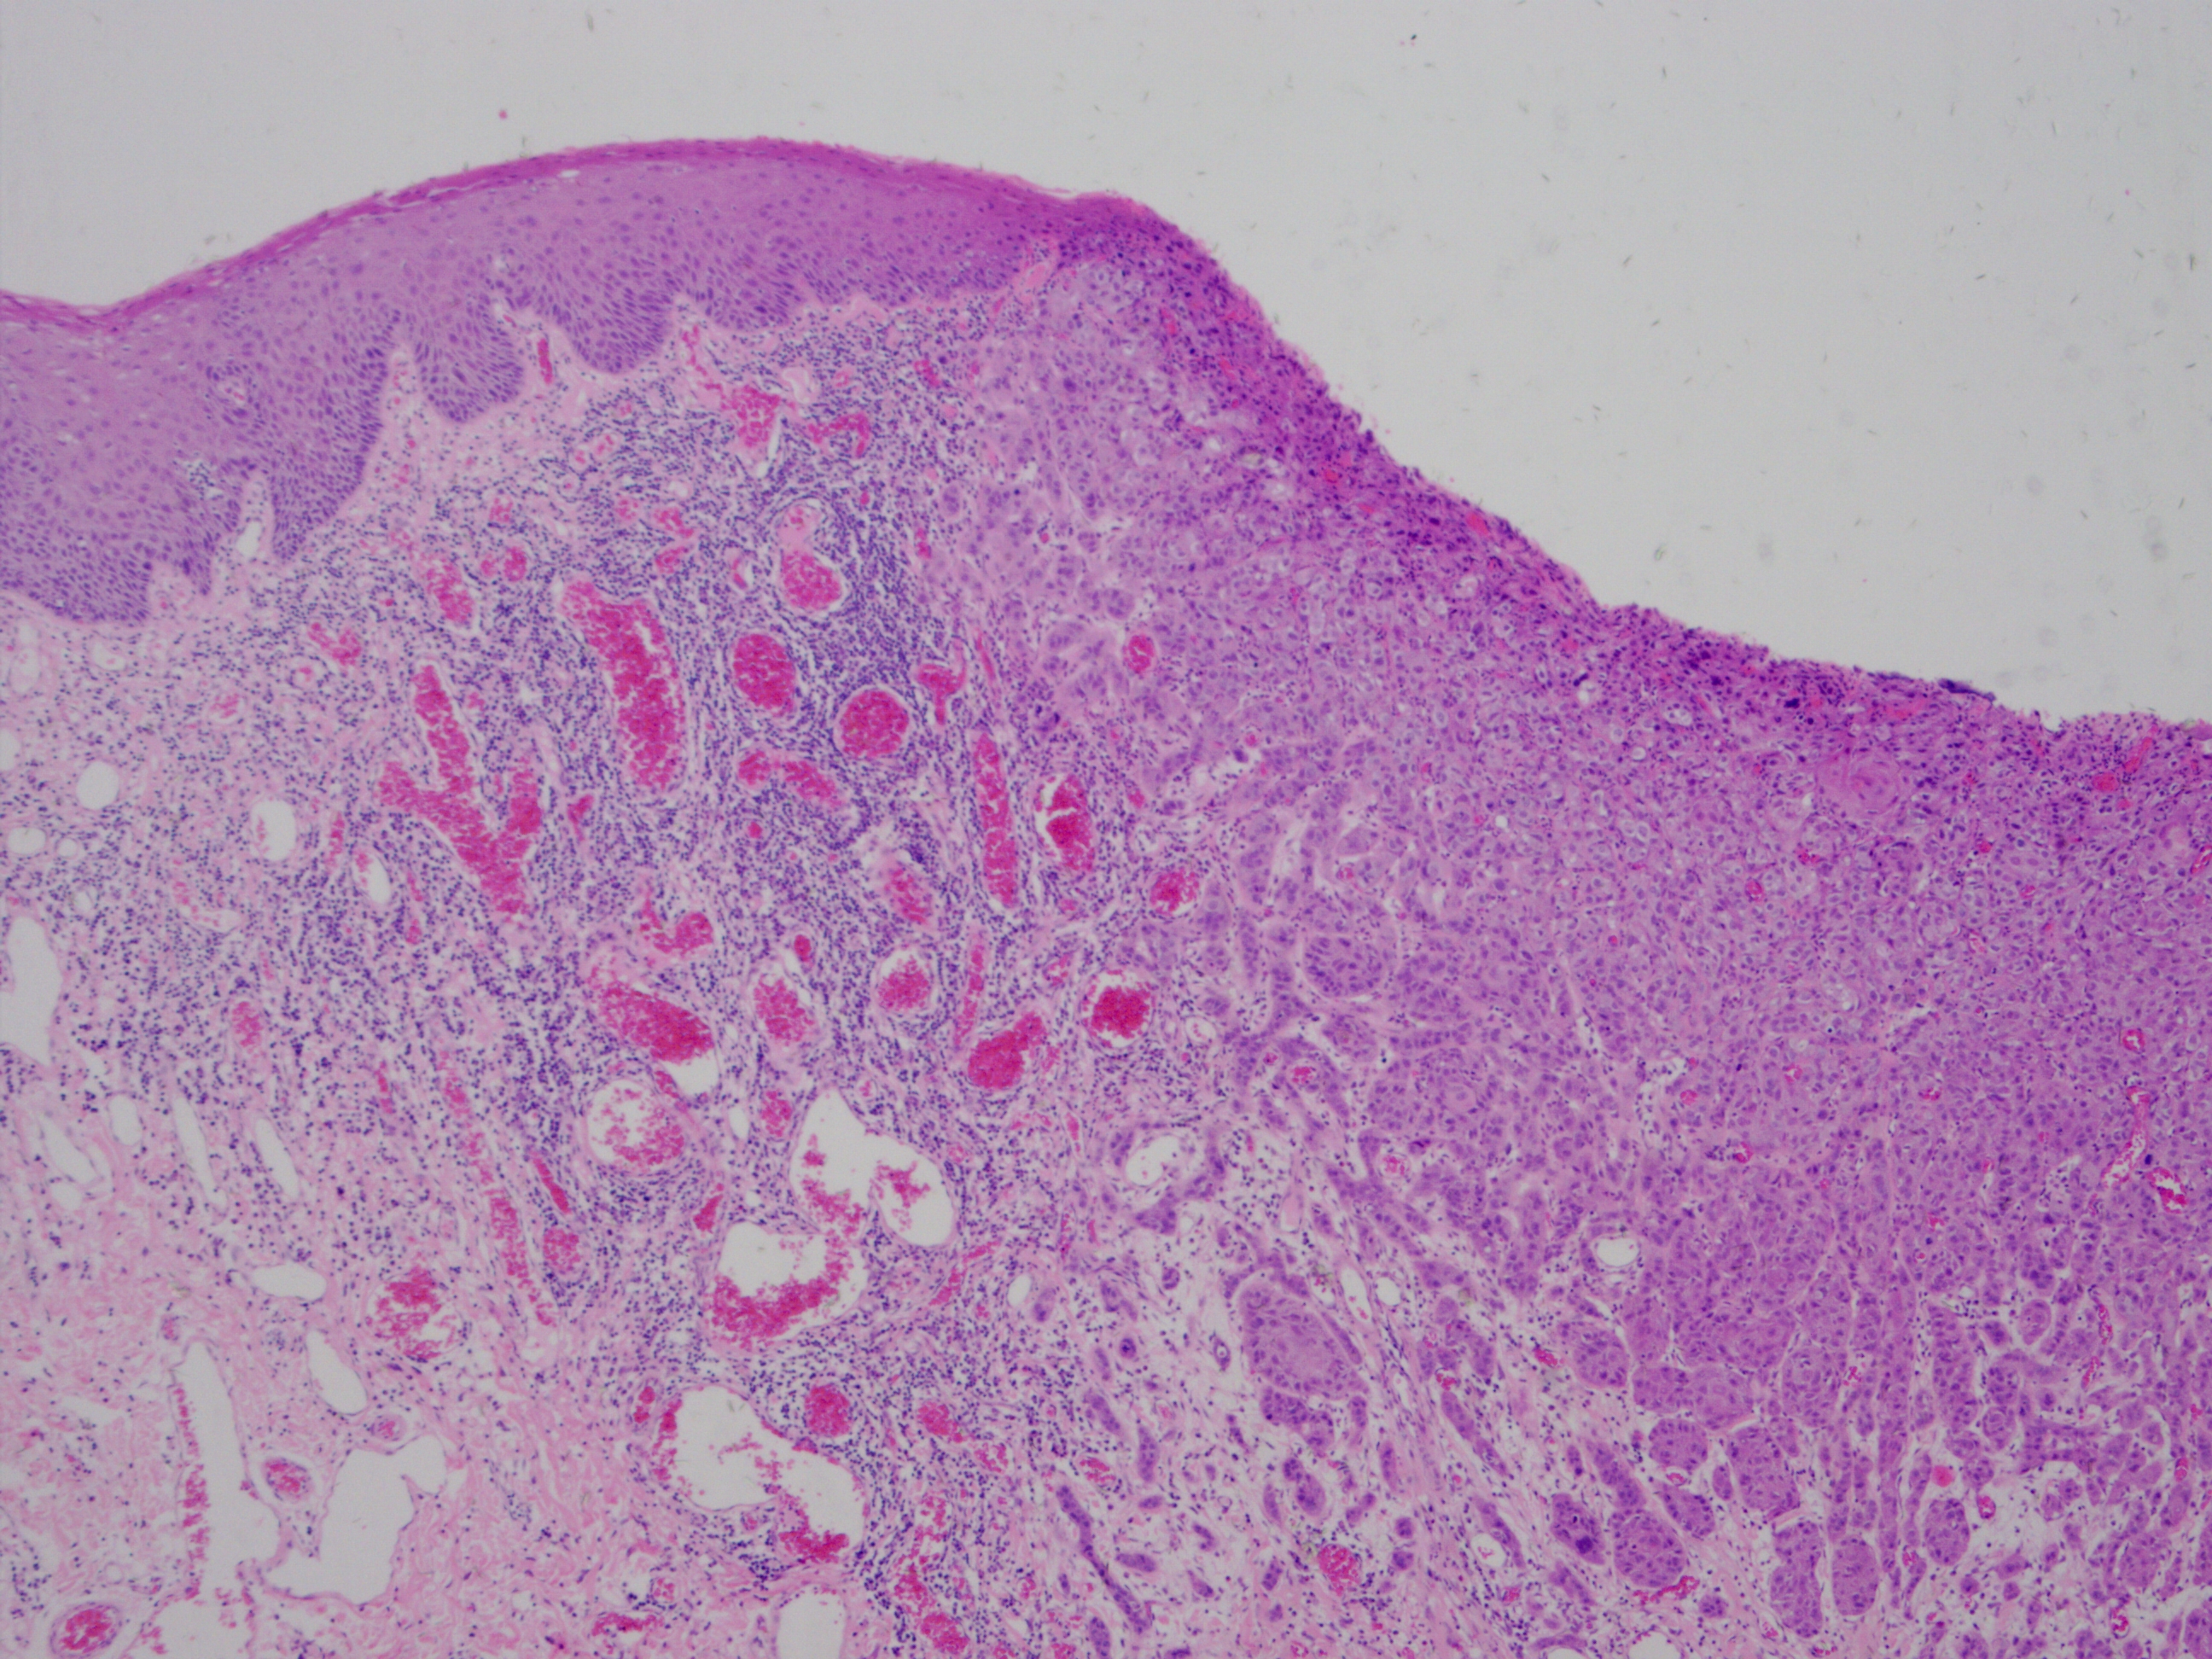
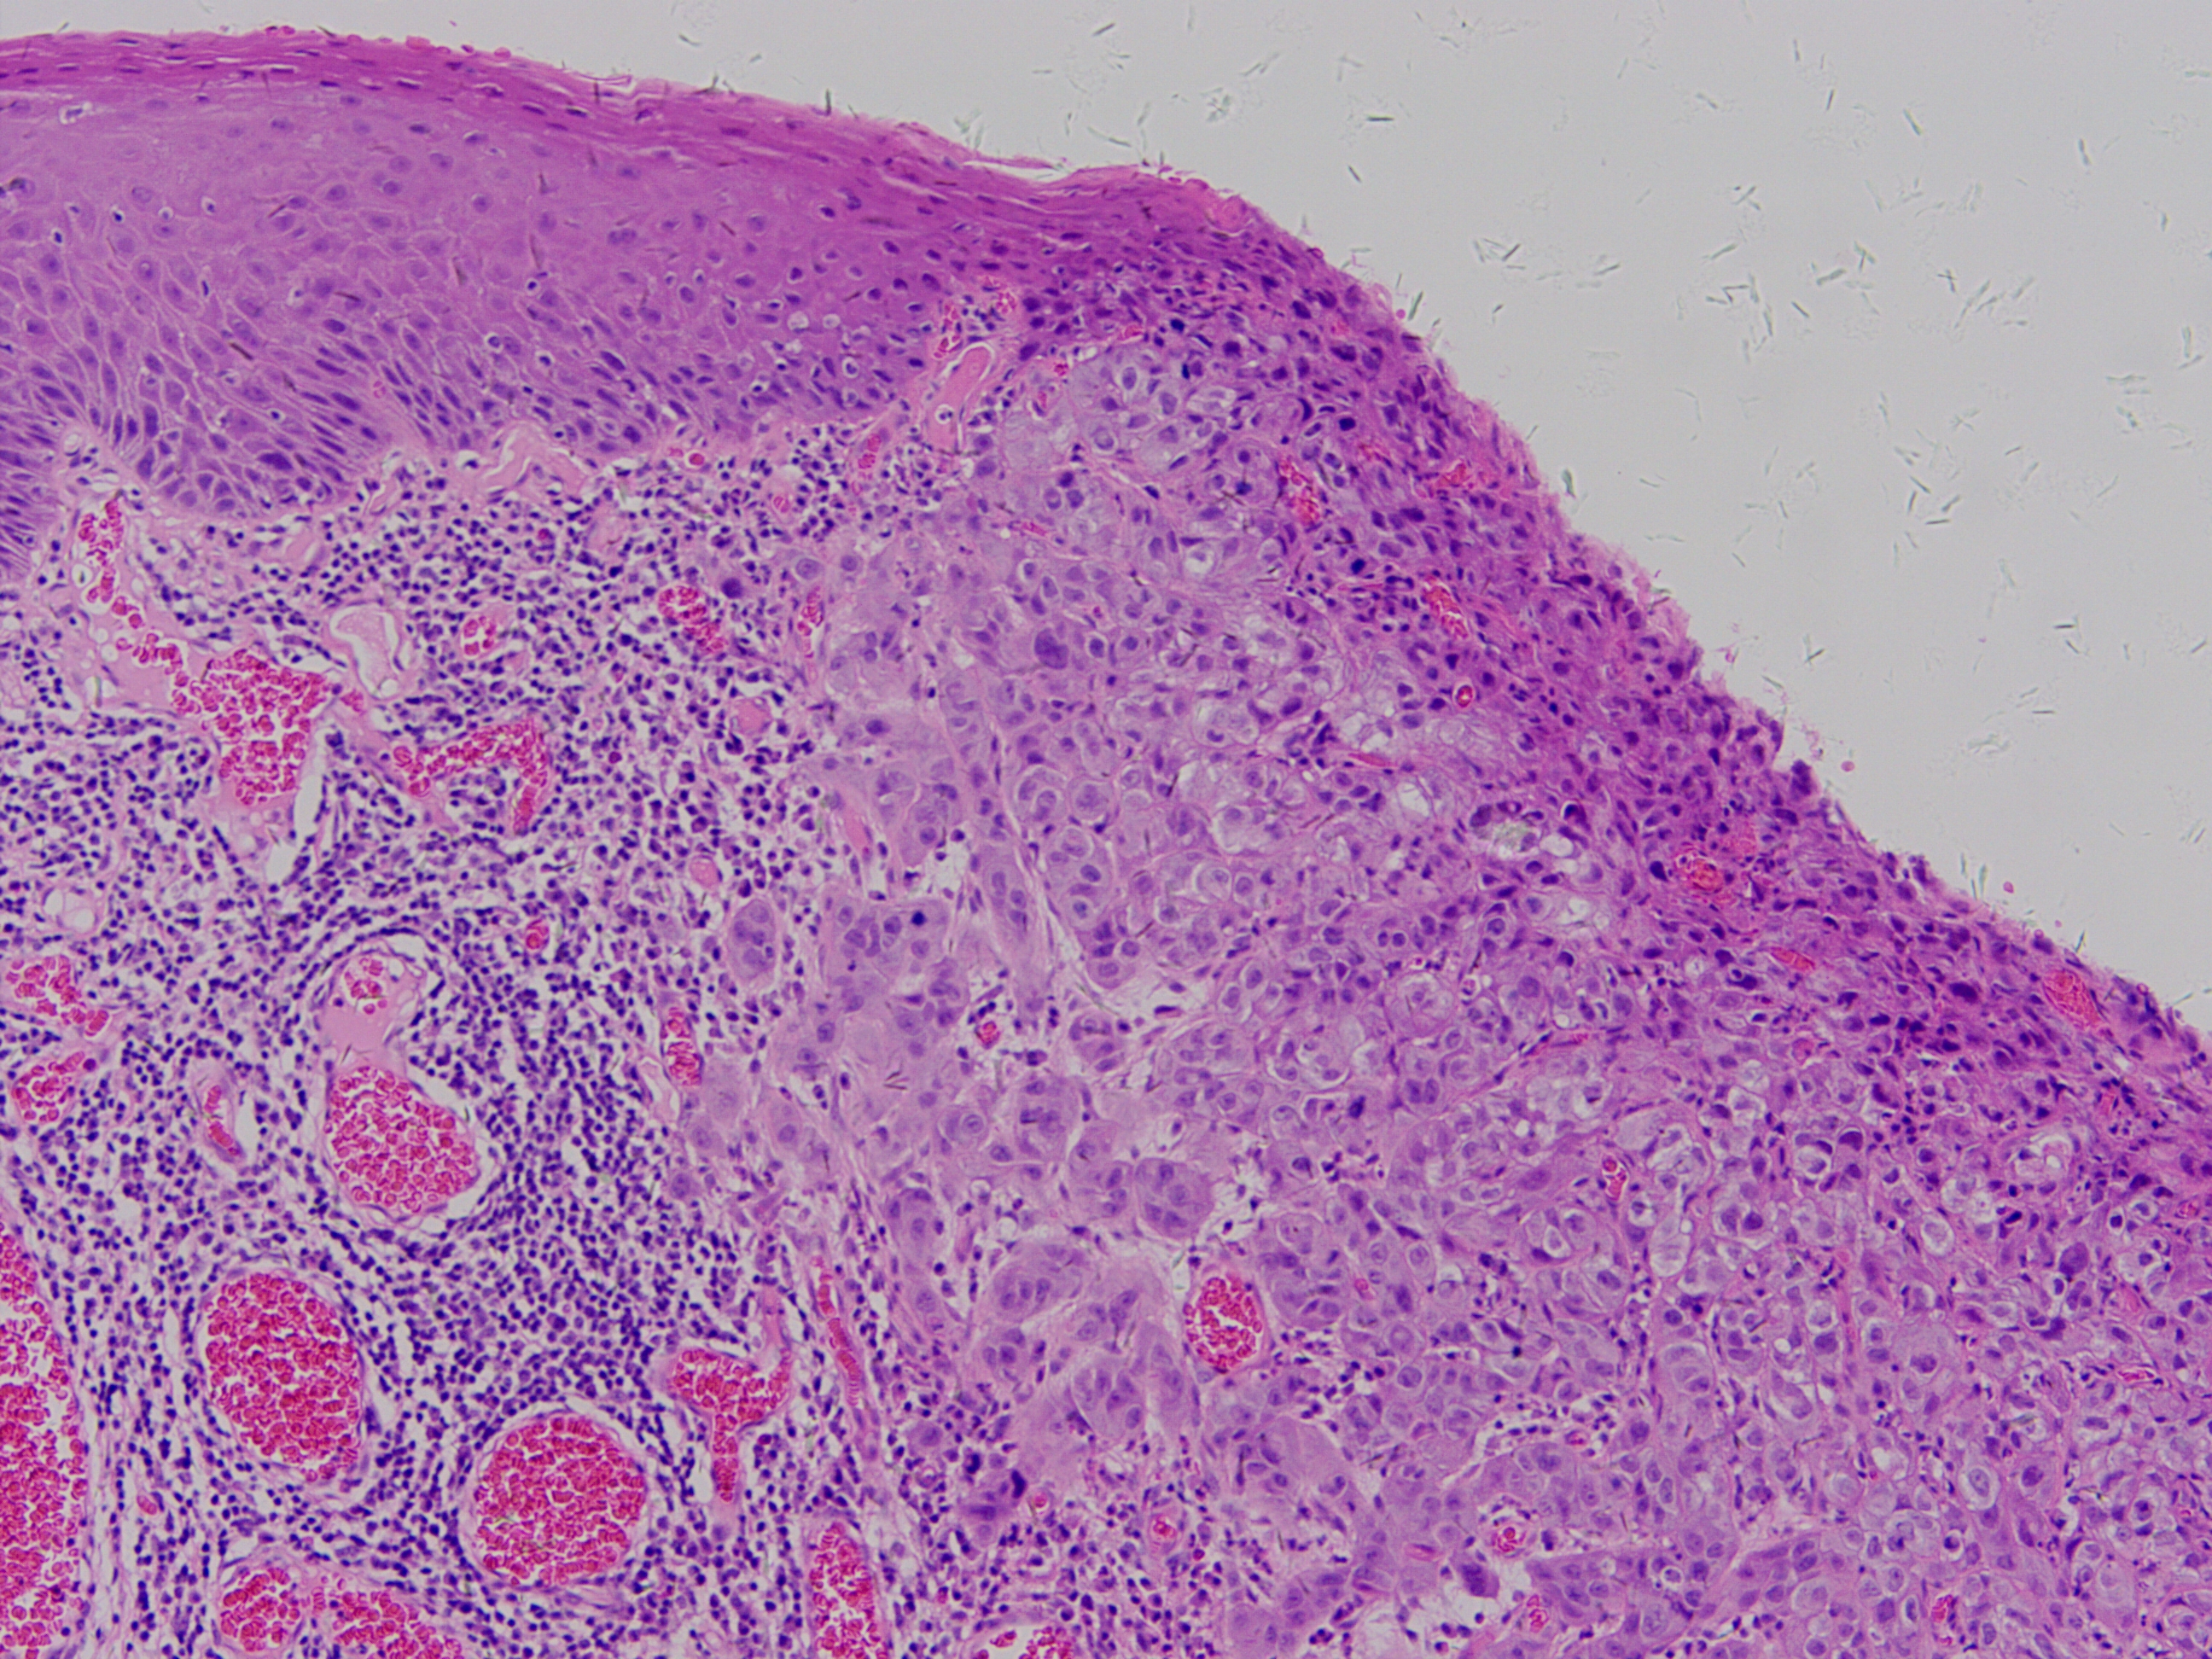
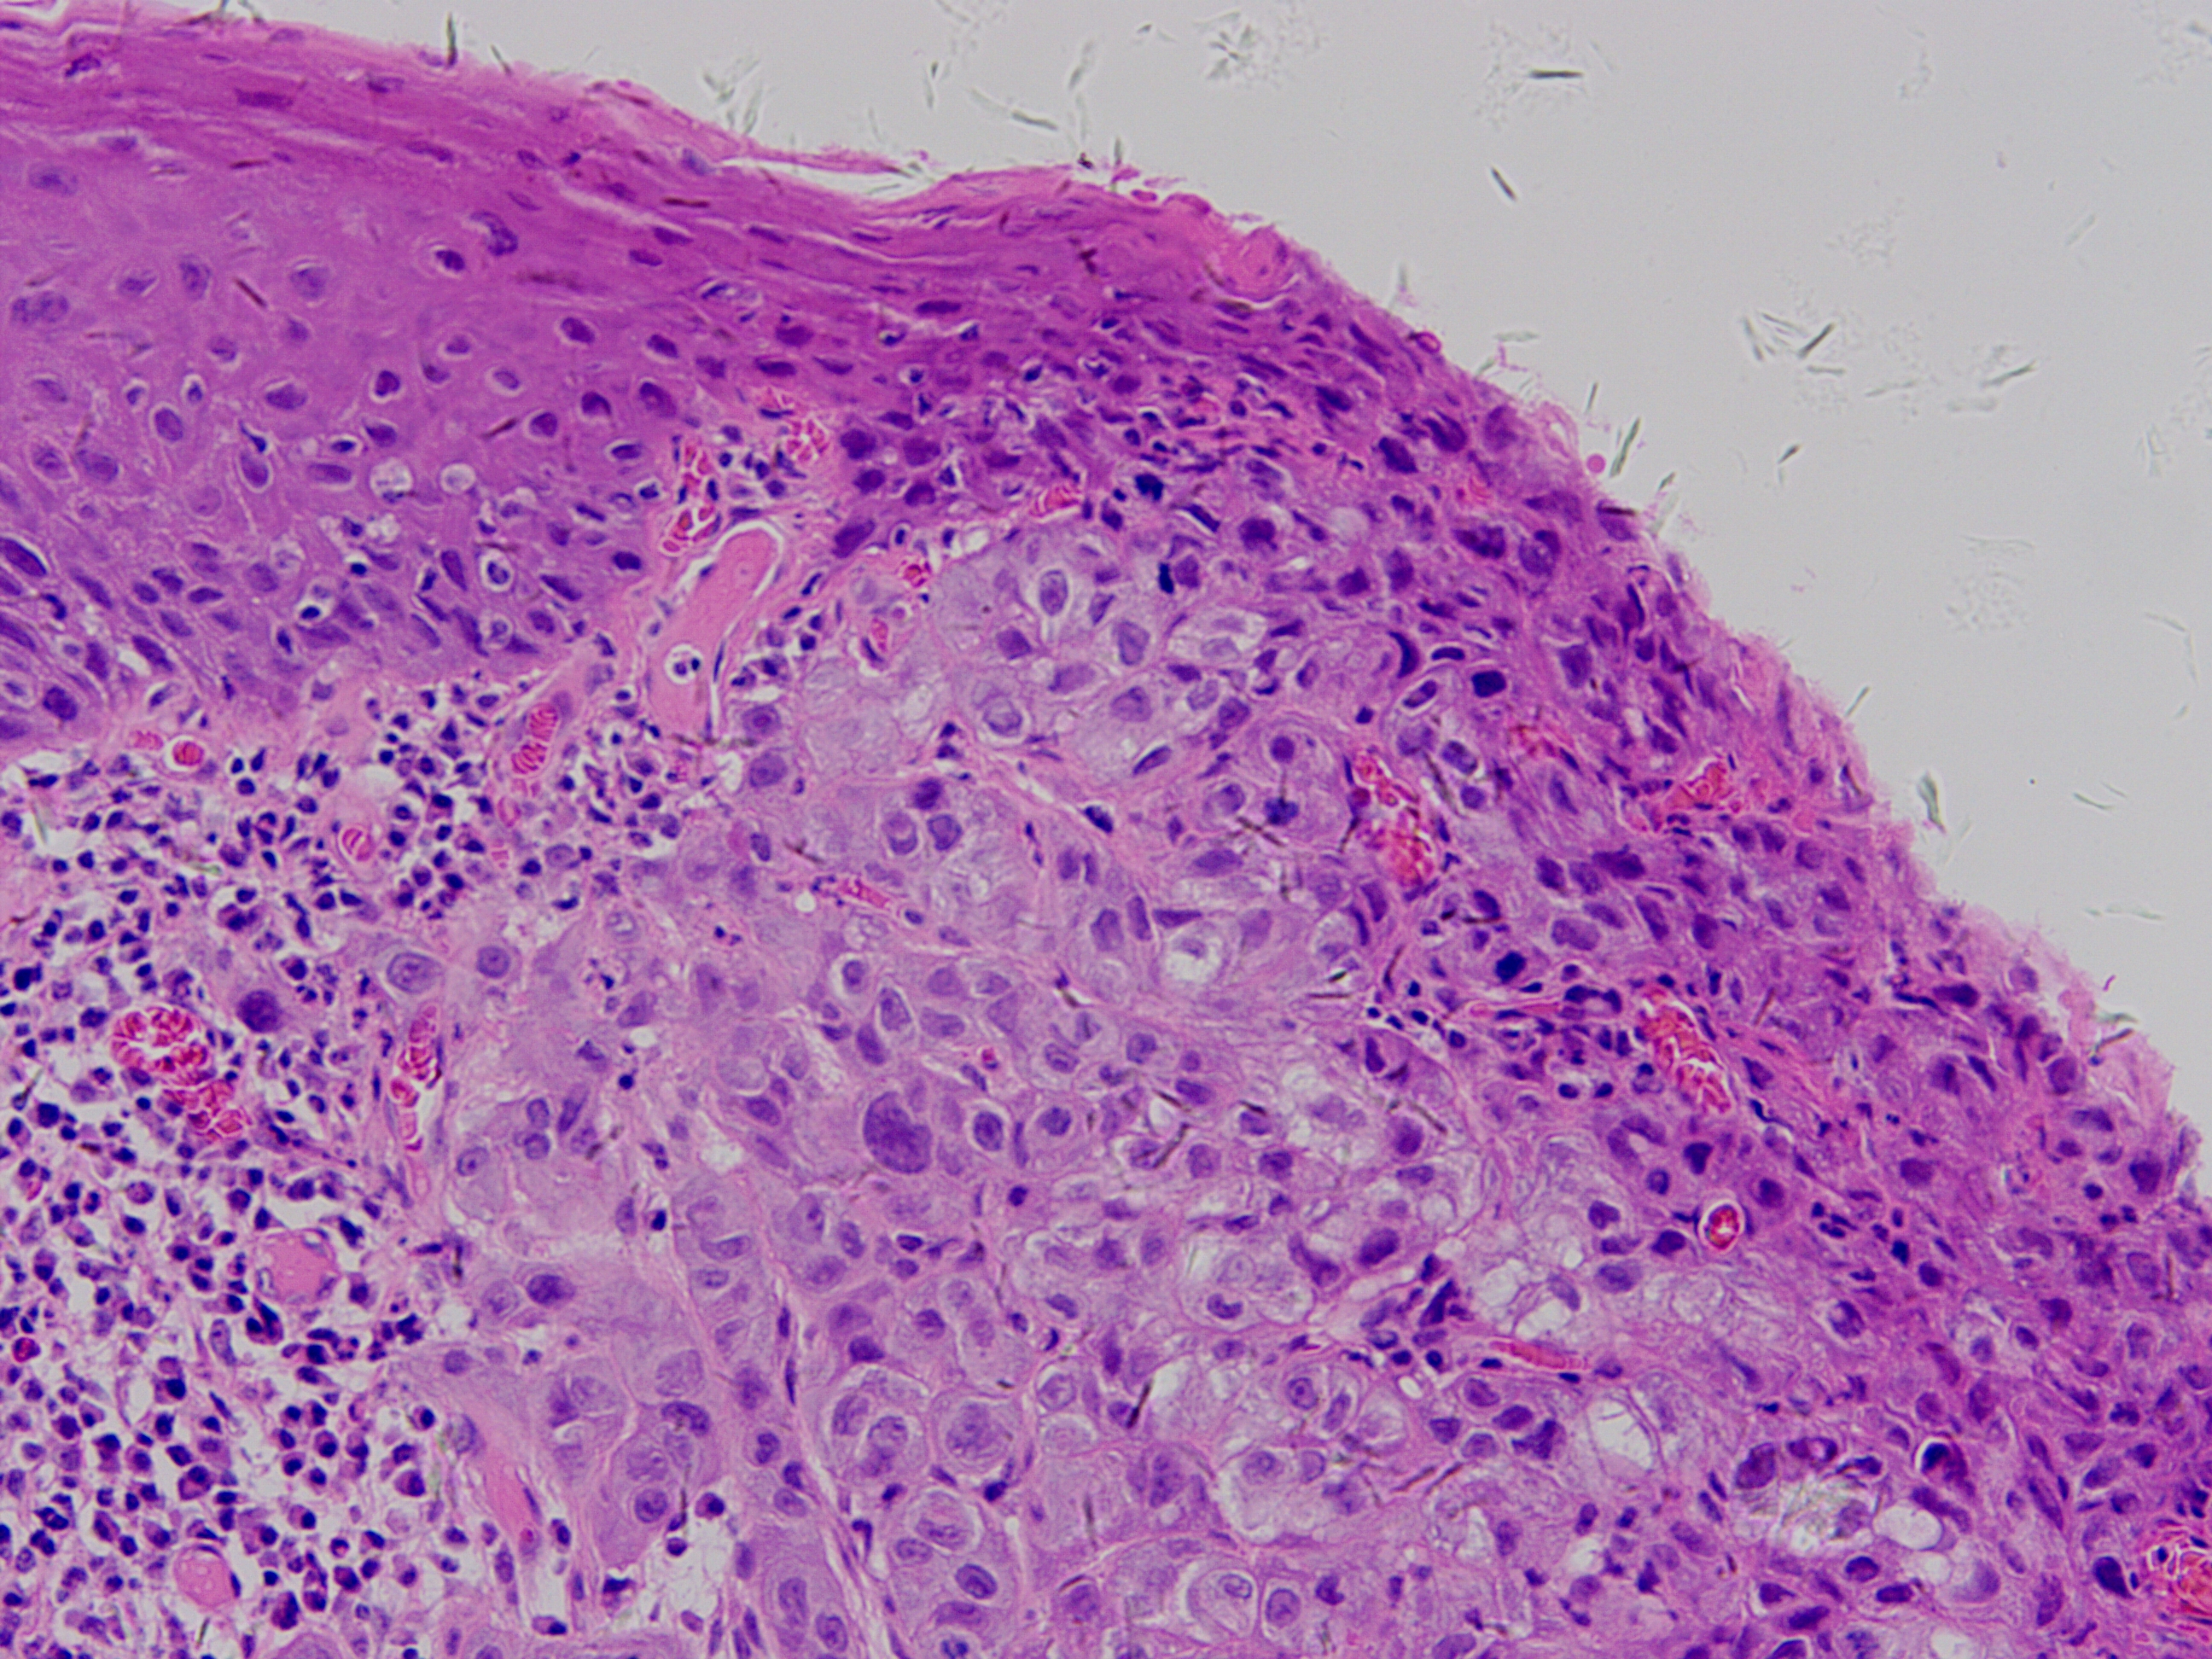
Histology of a lesion of the buccal mucosa (H&E). The pathologist photographed the tumor at ×40, ×100 and ×200, in that order.
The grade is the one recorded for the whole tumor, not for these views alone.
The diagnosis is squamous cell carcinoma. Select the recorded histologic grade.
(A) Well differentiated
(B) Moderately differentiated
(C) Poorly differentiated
Moderately differentiated (option B).